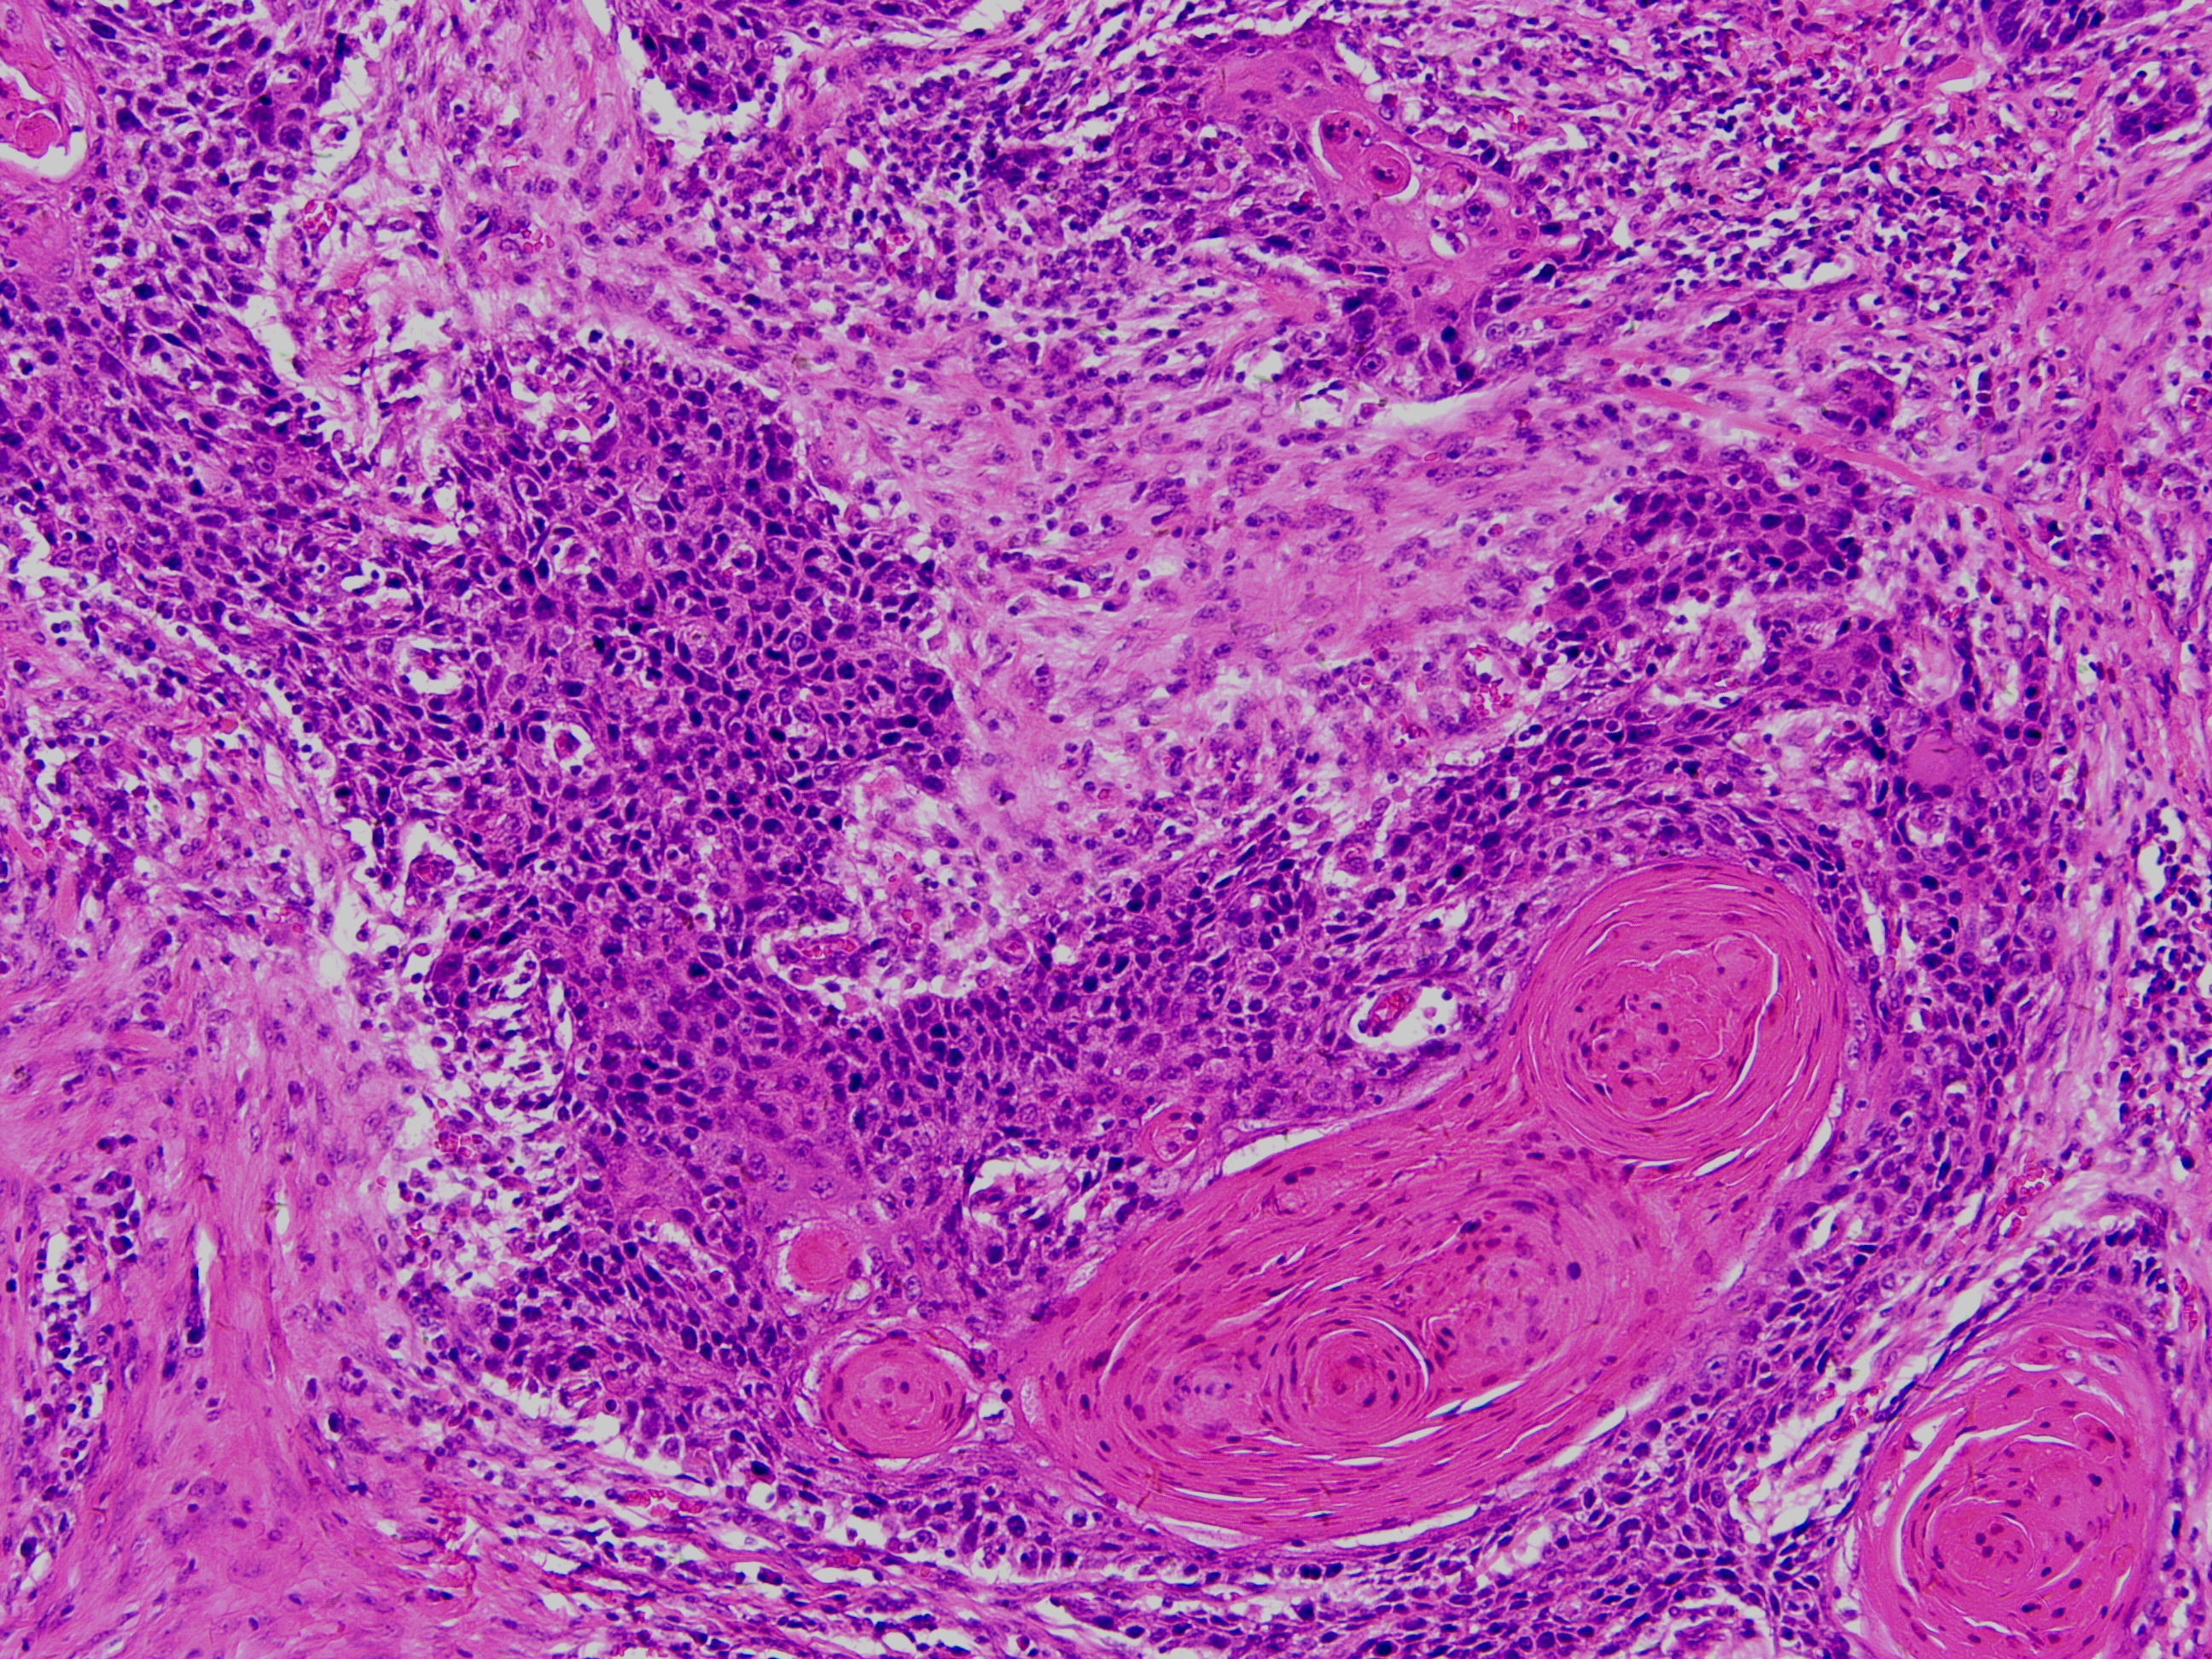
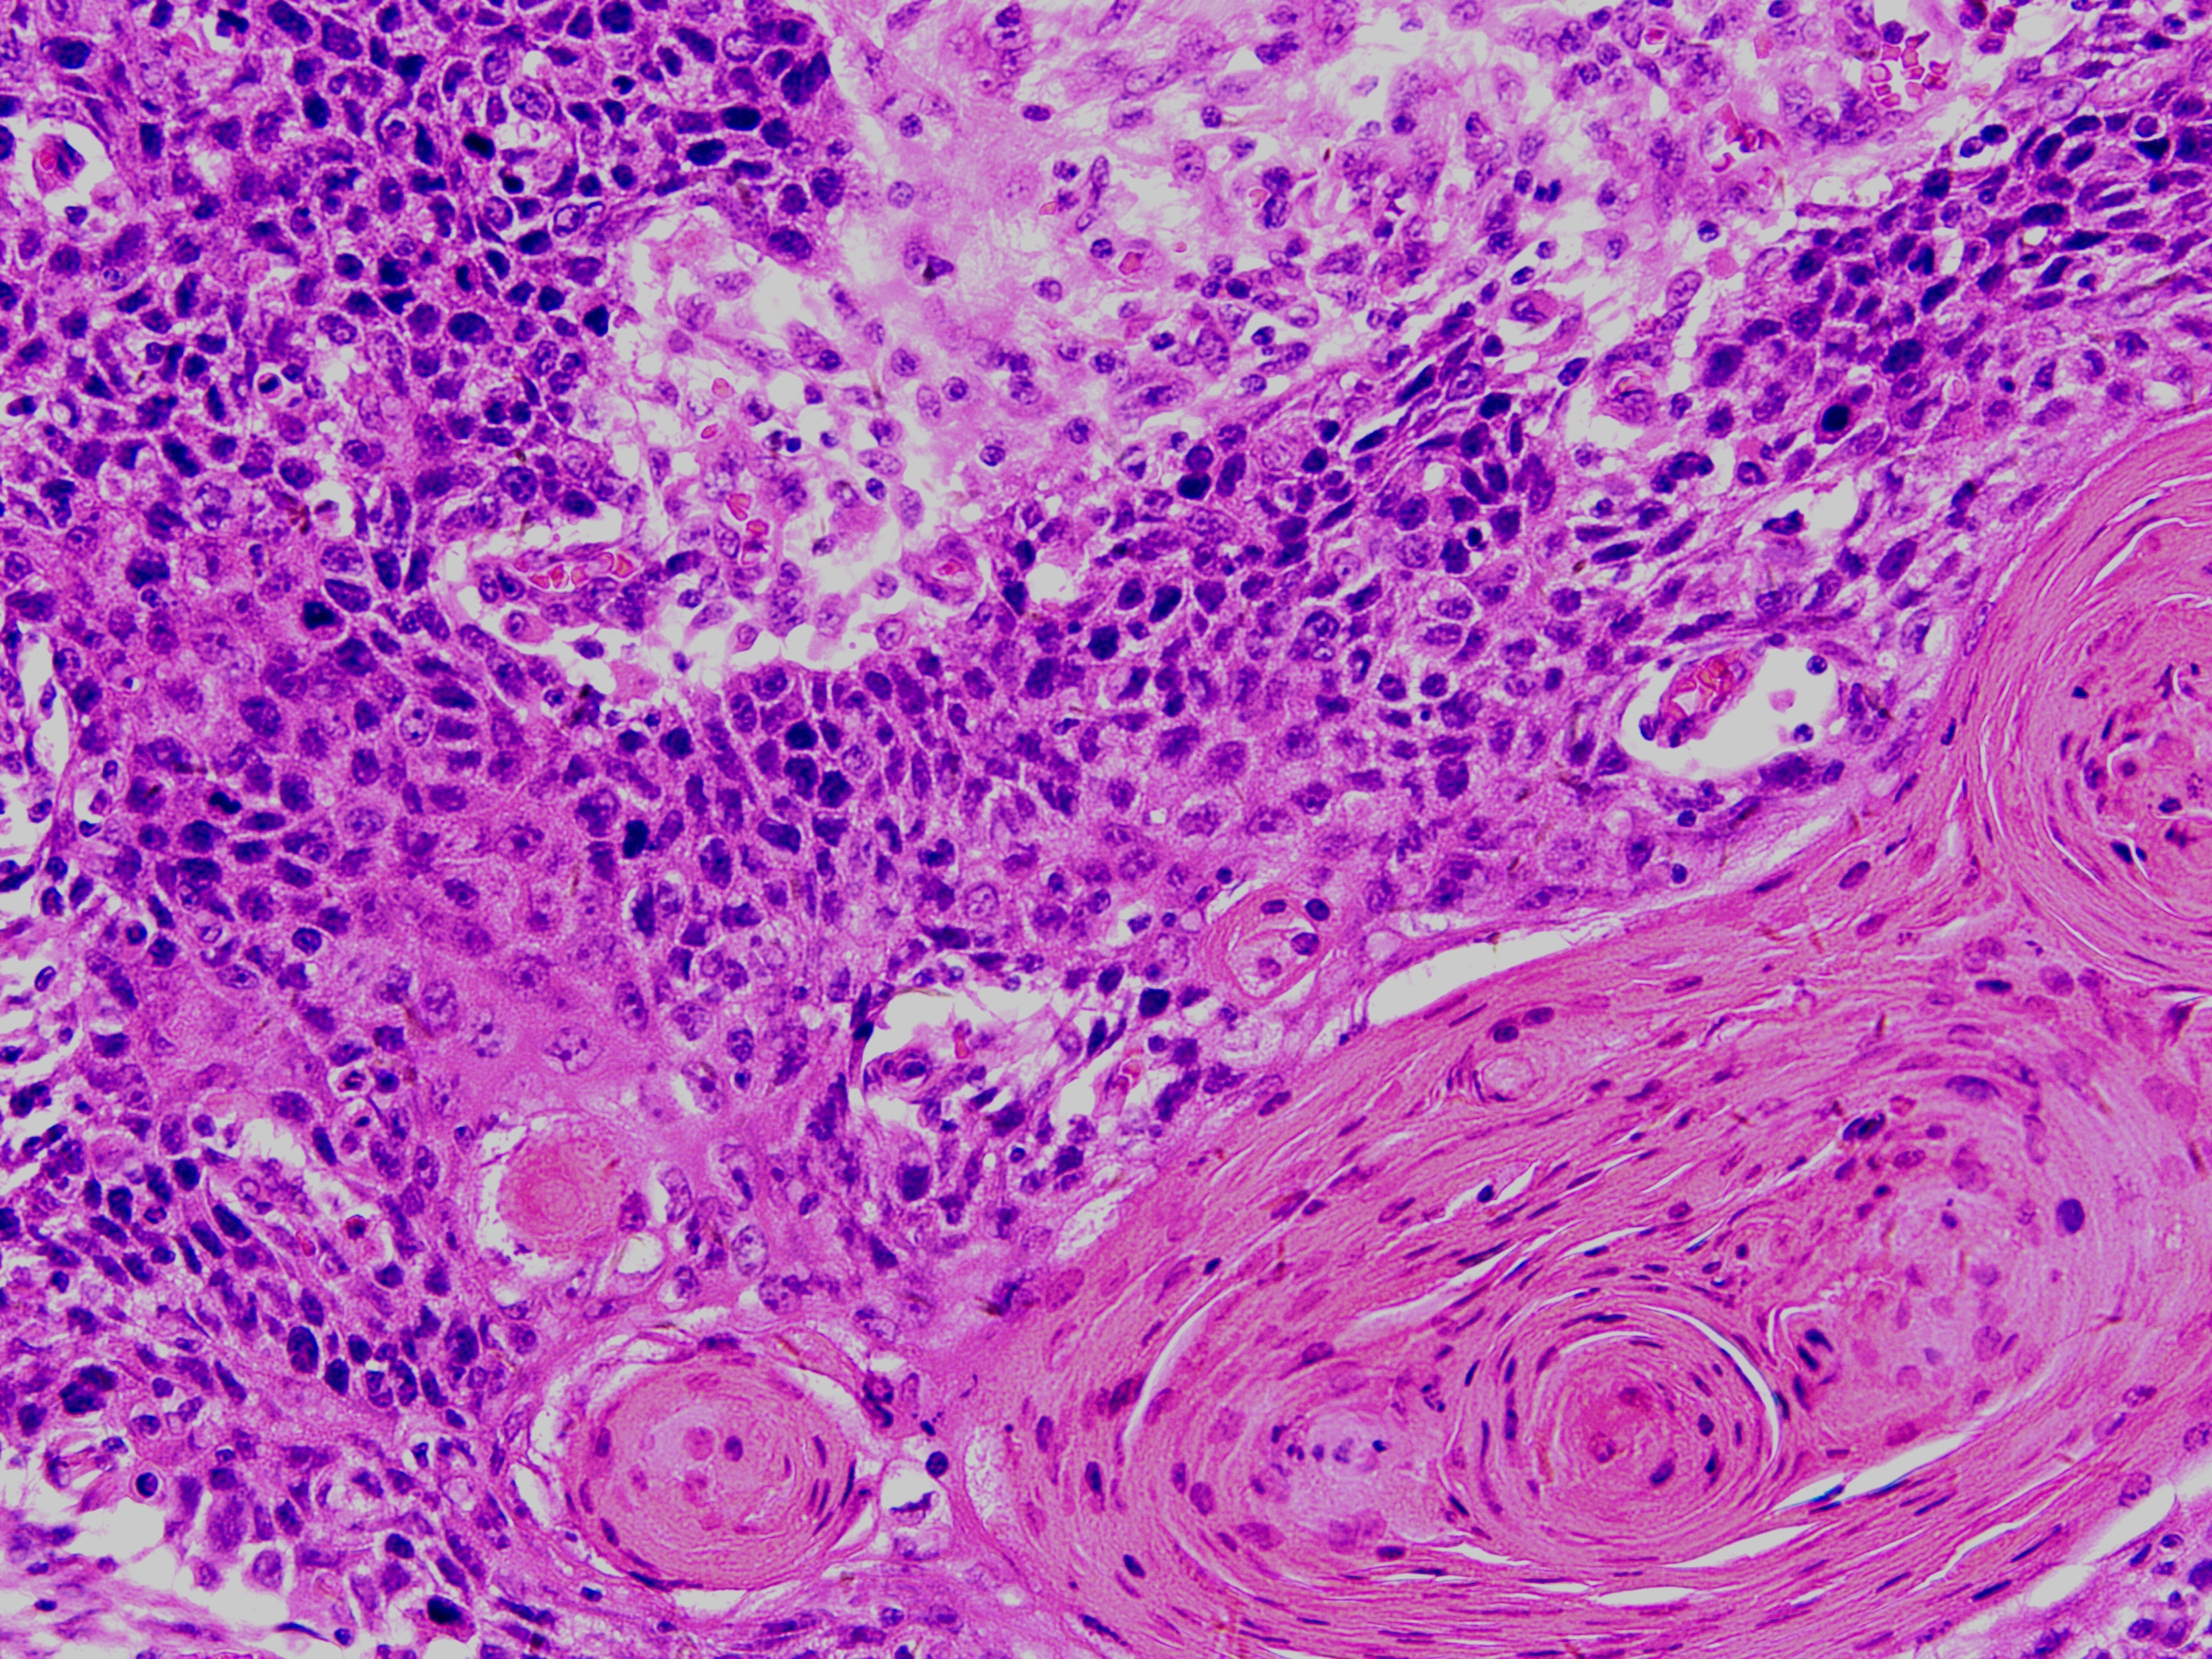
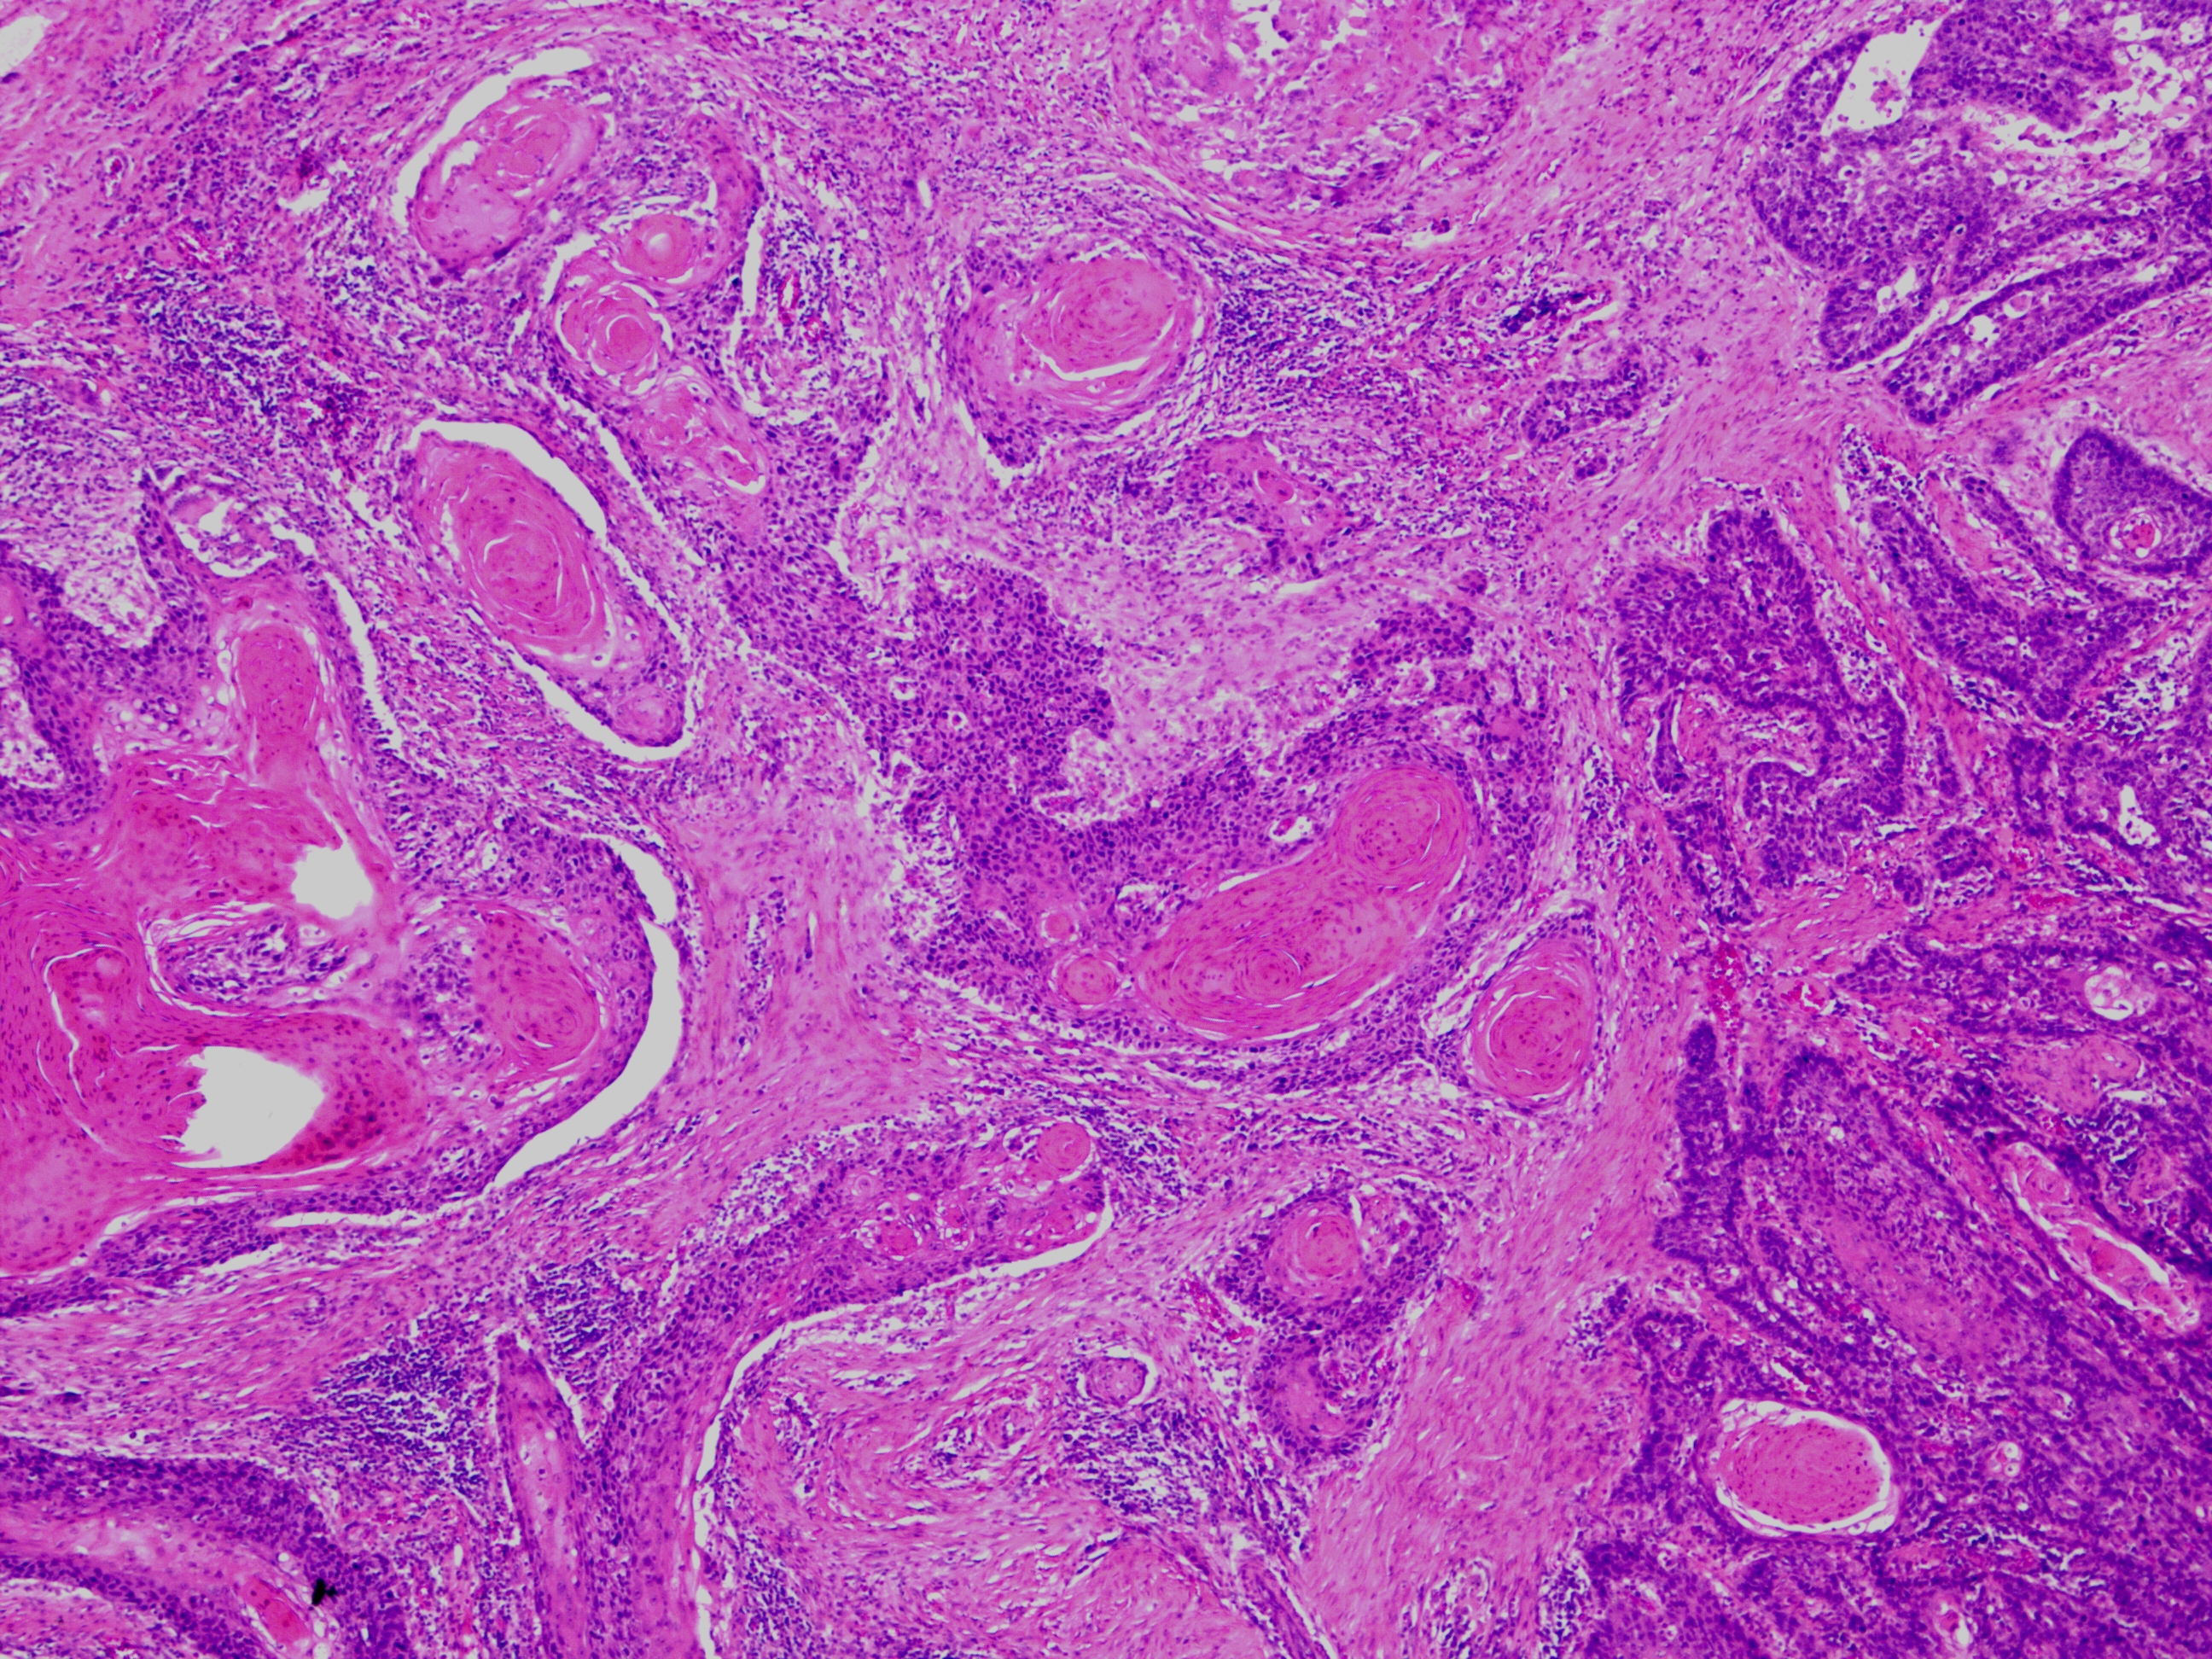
Histology of a lesion of the gingiva or jaw (H&E). The pathologist photographed the core of the tumor at ×100, ×200 and ×40, in that order.
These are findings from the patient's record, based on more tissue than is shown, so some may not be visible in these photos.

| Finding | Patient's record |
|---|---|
| Diagnosis | squamous cell carcinoma |
| Tumor differentiation | well differentiated |
| Perineural invasion | none recorded |
| Vascular invasion | none recorded |
| Lymph node metastasis | yes |
| Surgical margin | negative |